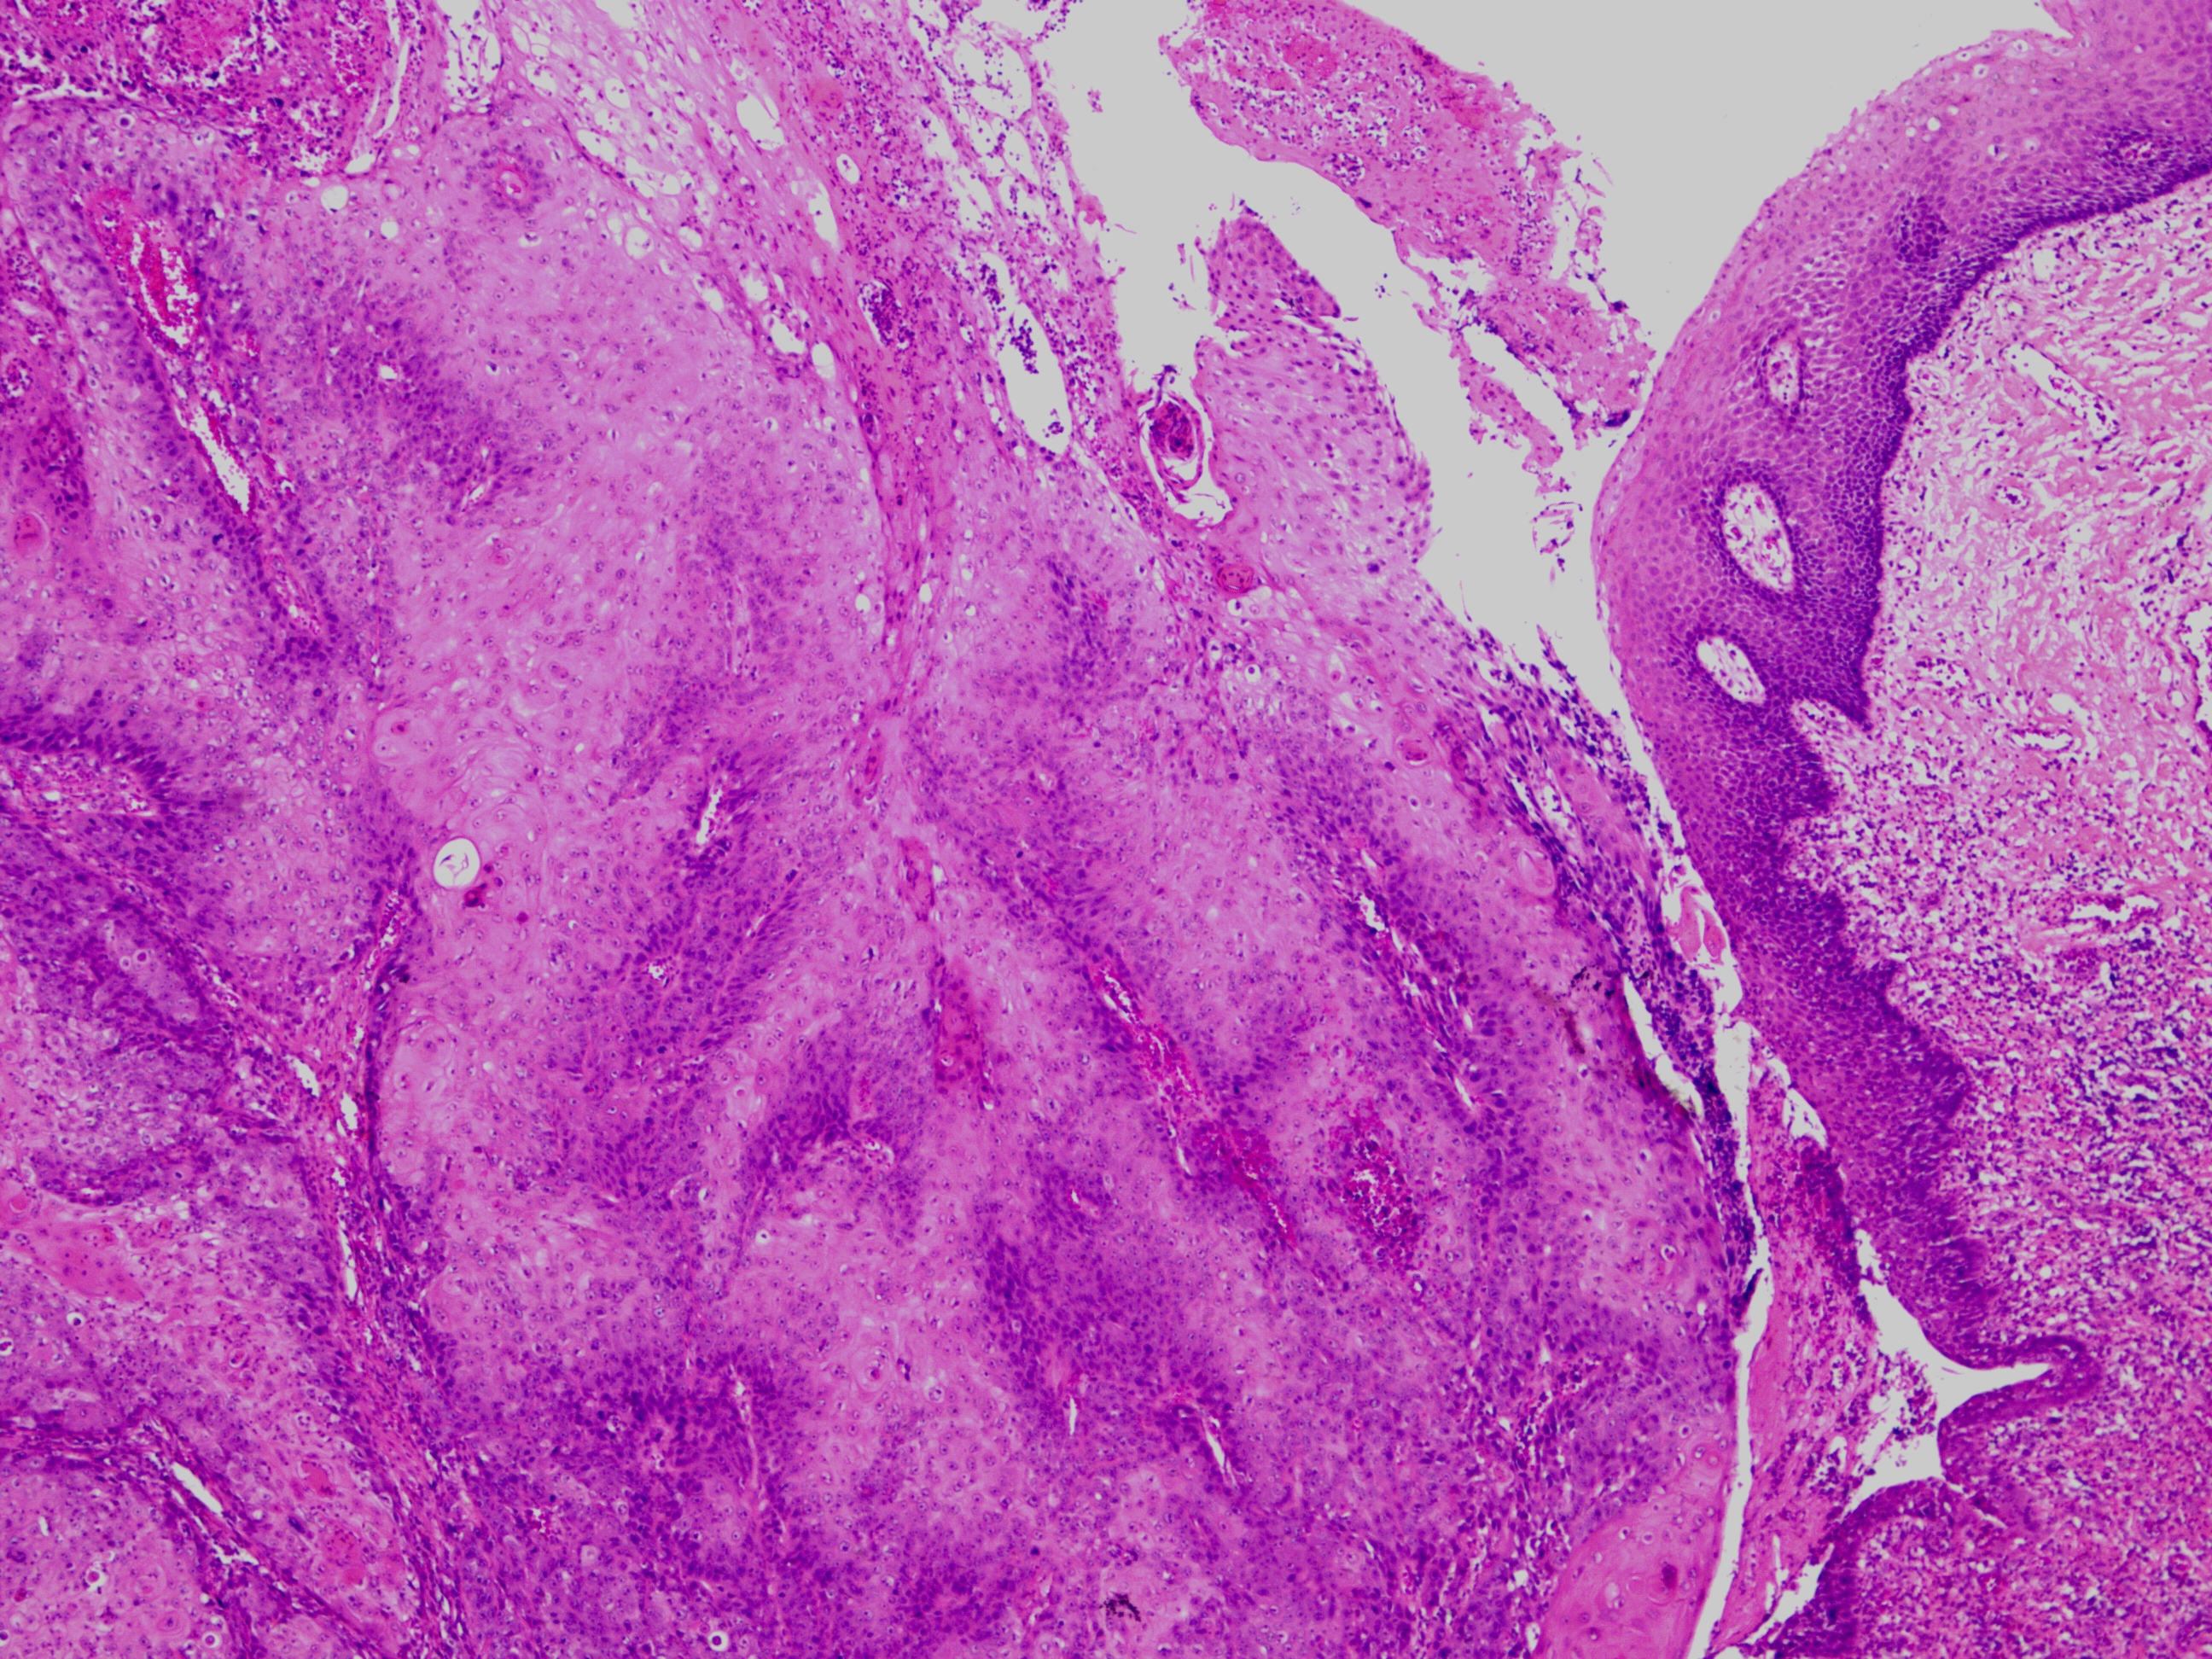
View 1: original magnification ×40.
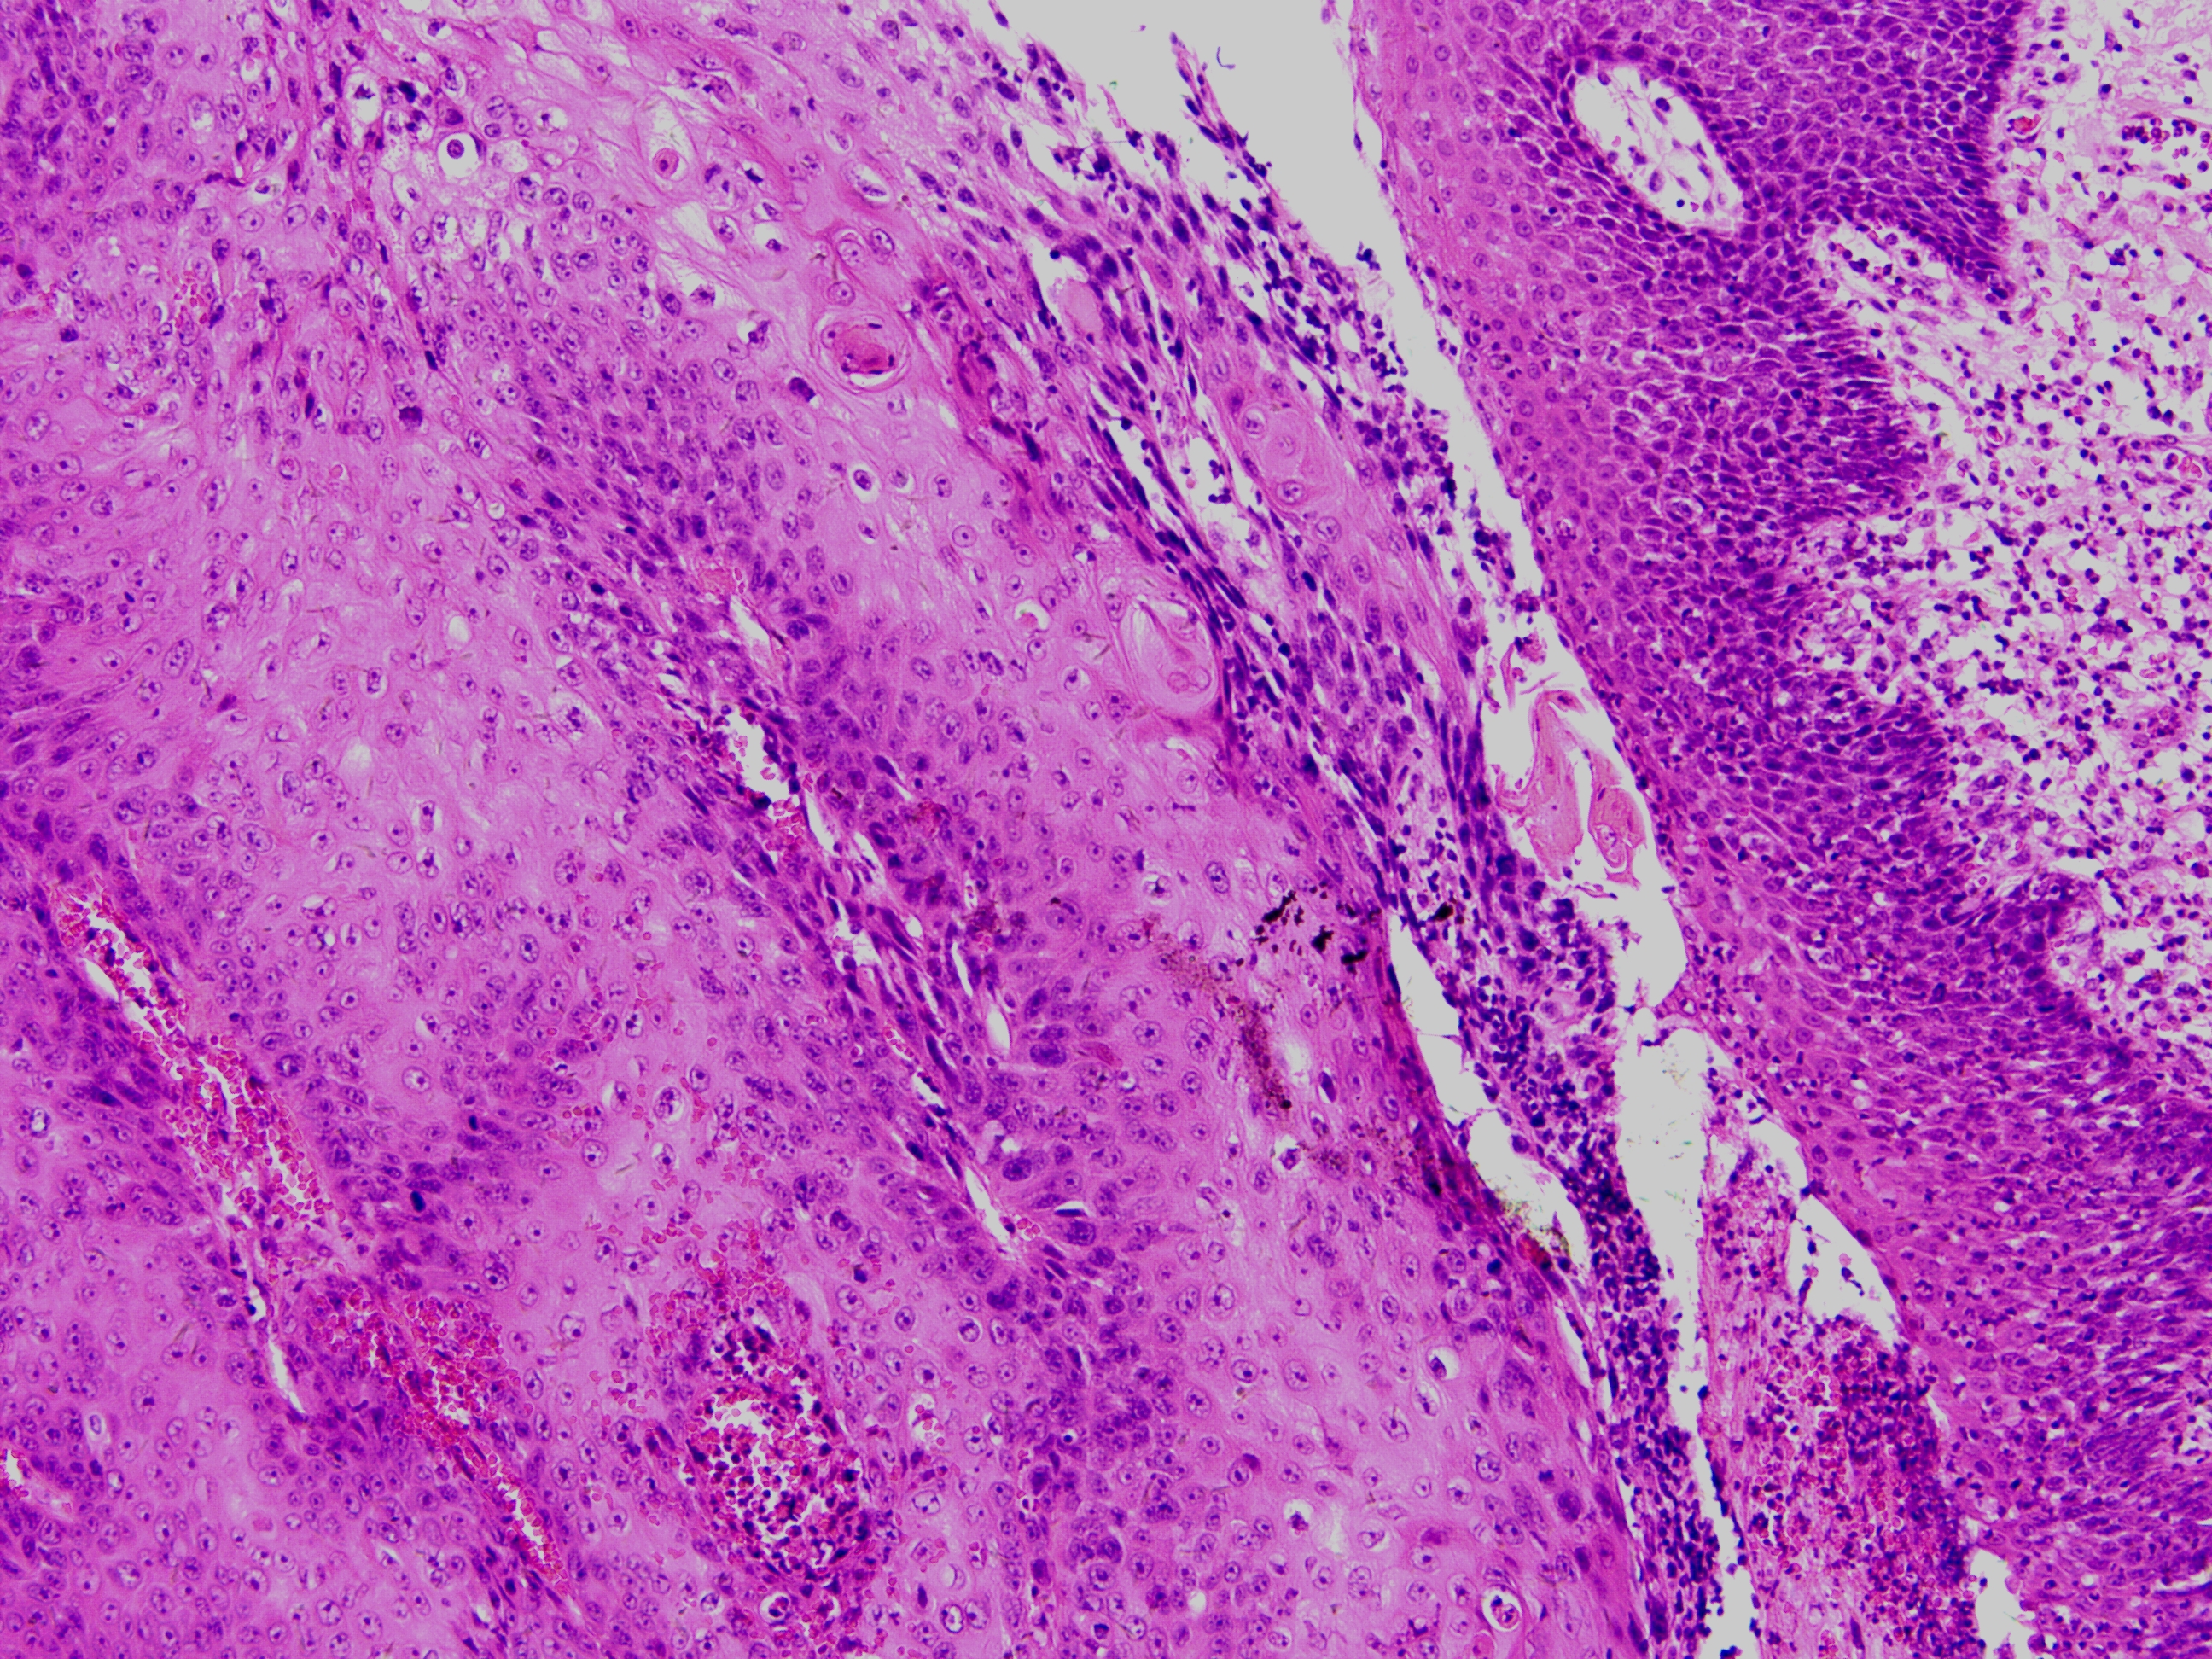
View 2: original magnification ×100.
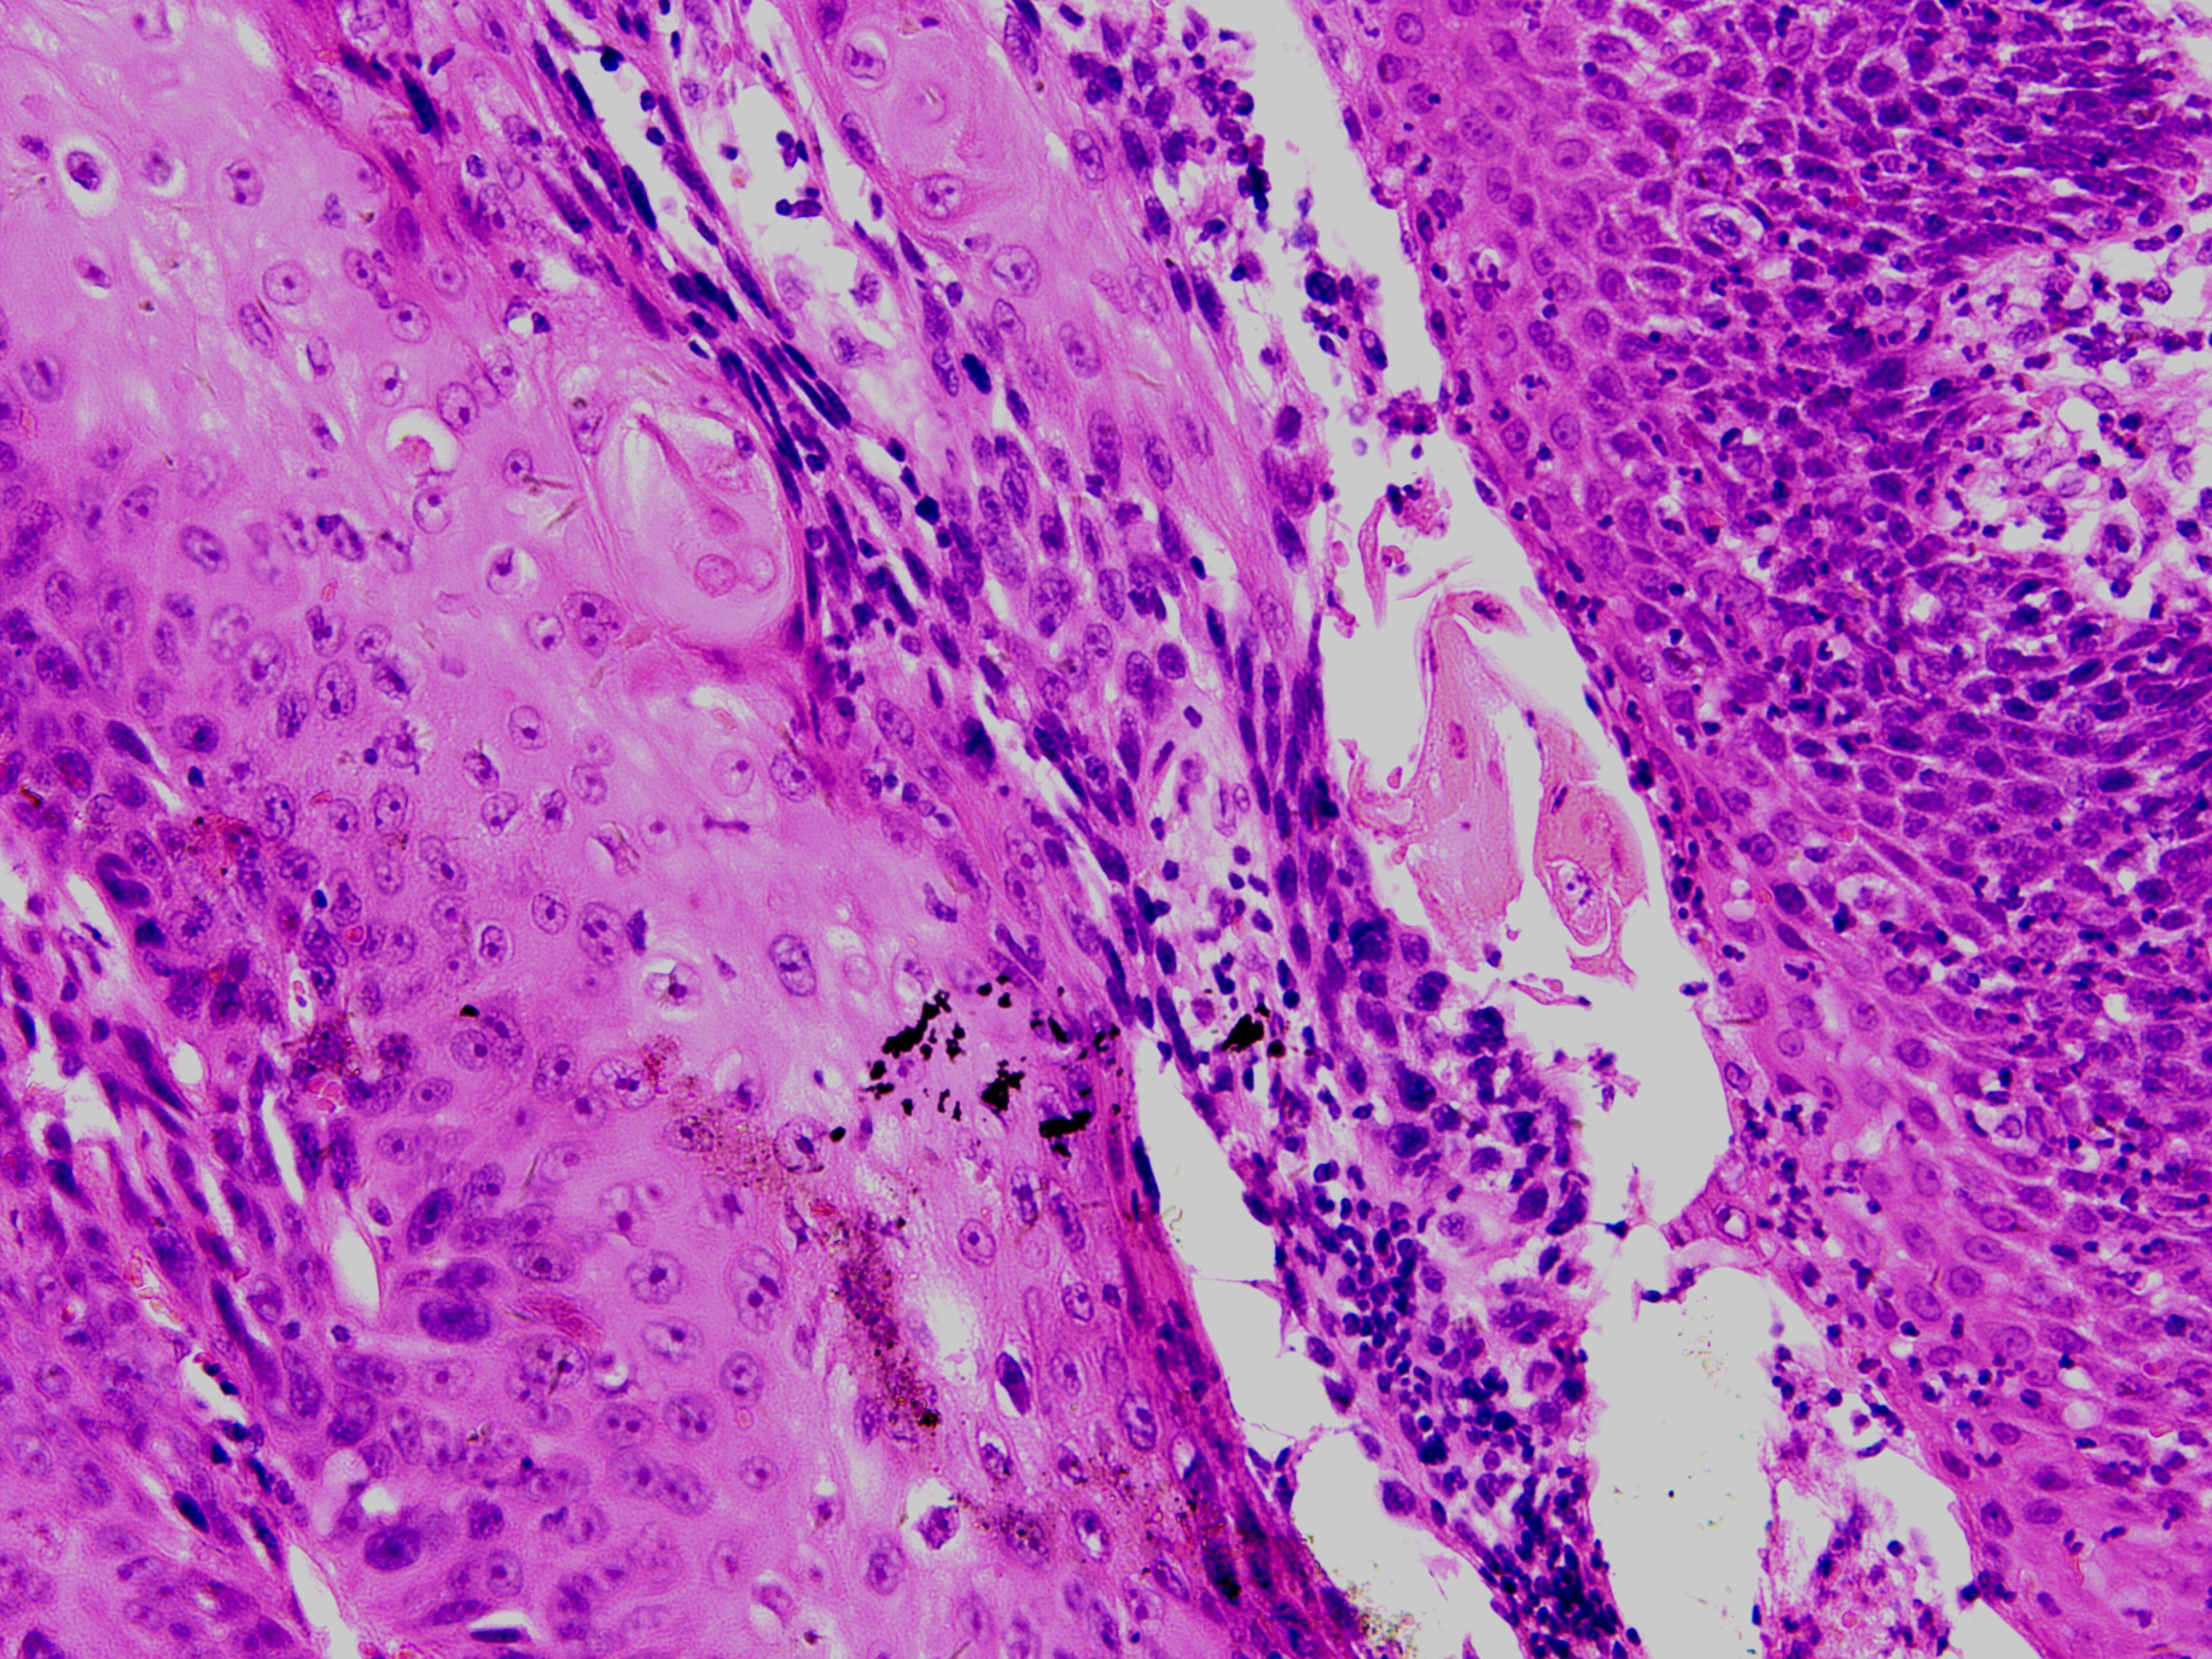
View 3: original magnification ×200.
Hematoxylin and eosin section from the gingiva or jaw, with the lesion photographed through the microscope.
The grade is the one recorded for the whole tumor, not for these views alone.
The tumor was diagnosed as moderately differentiated squamous cell carcinoma (G2).